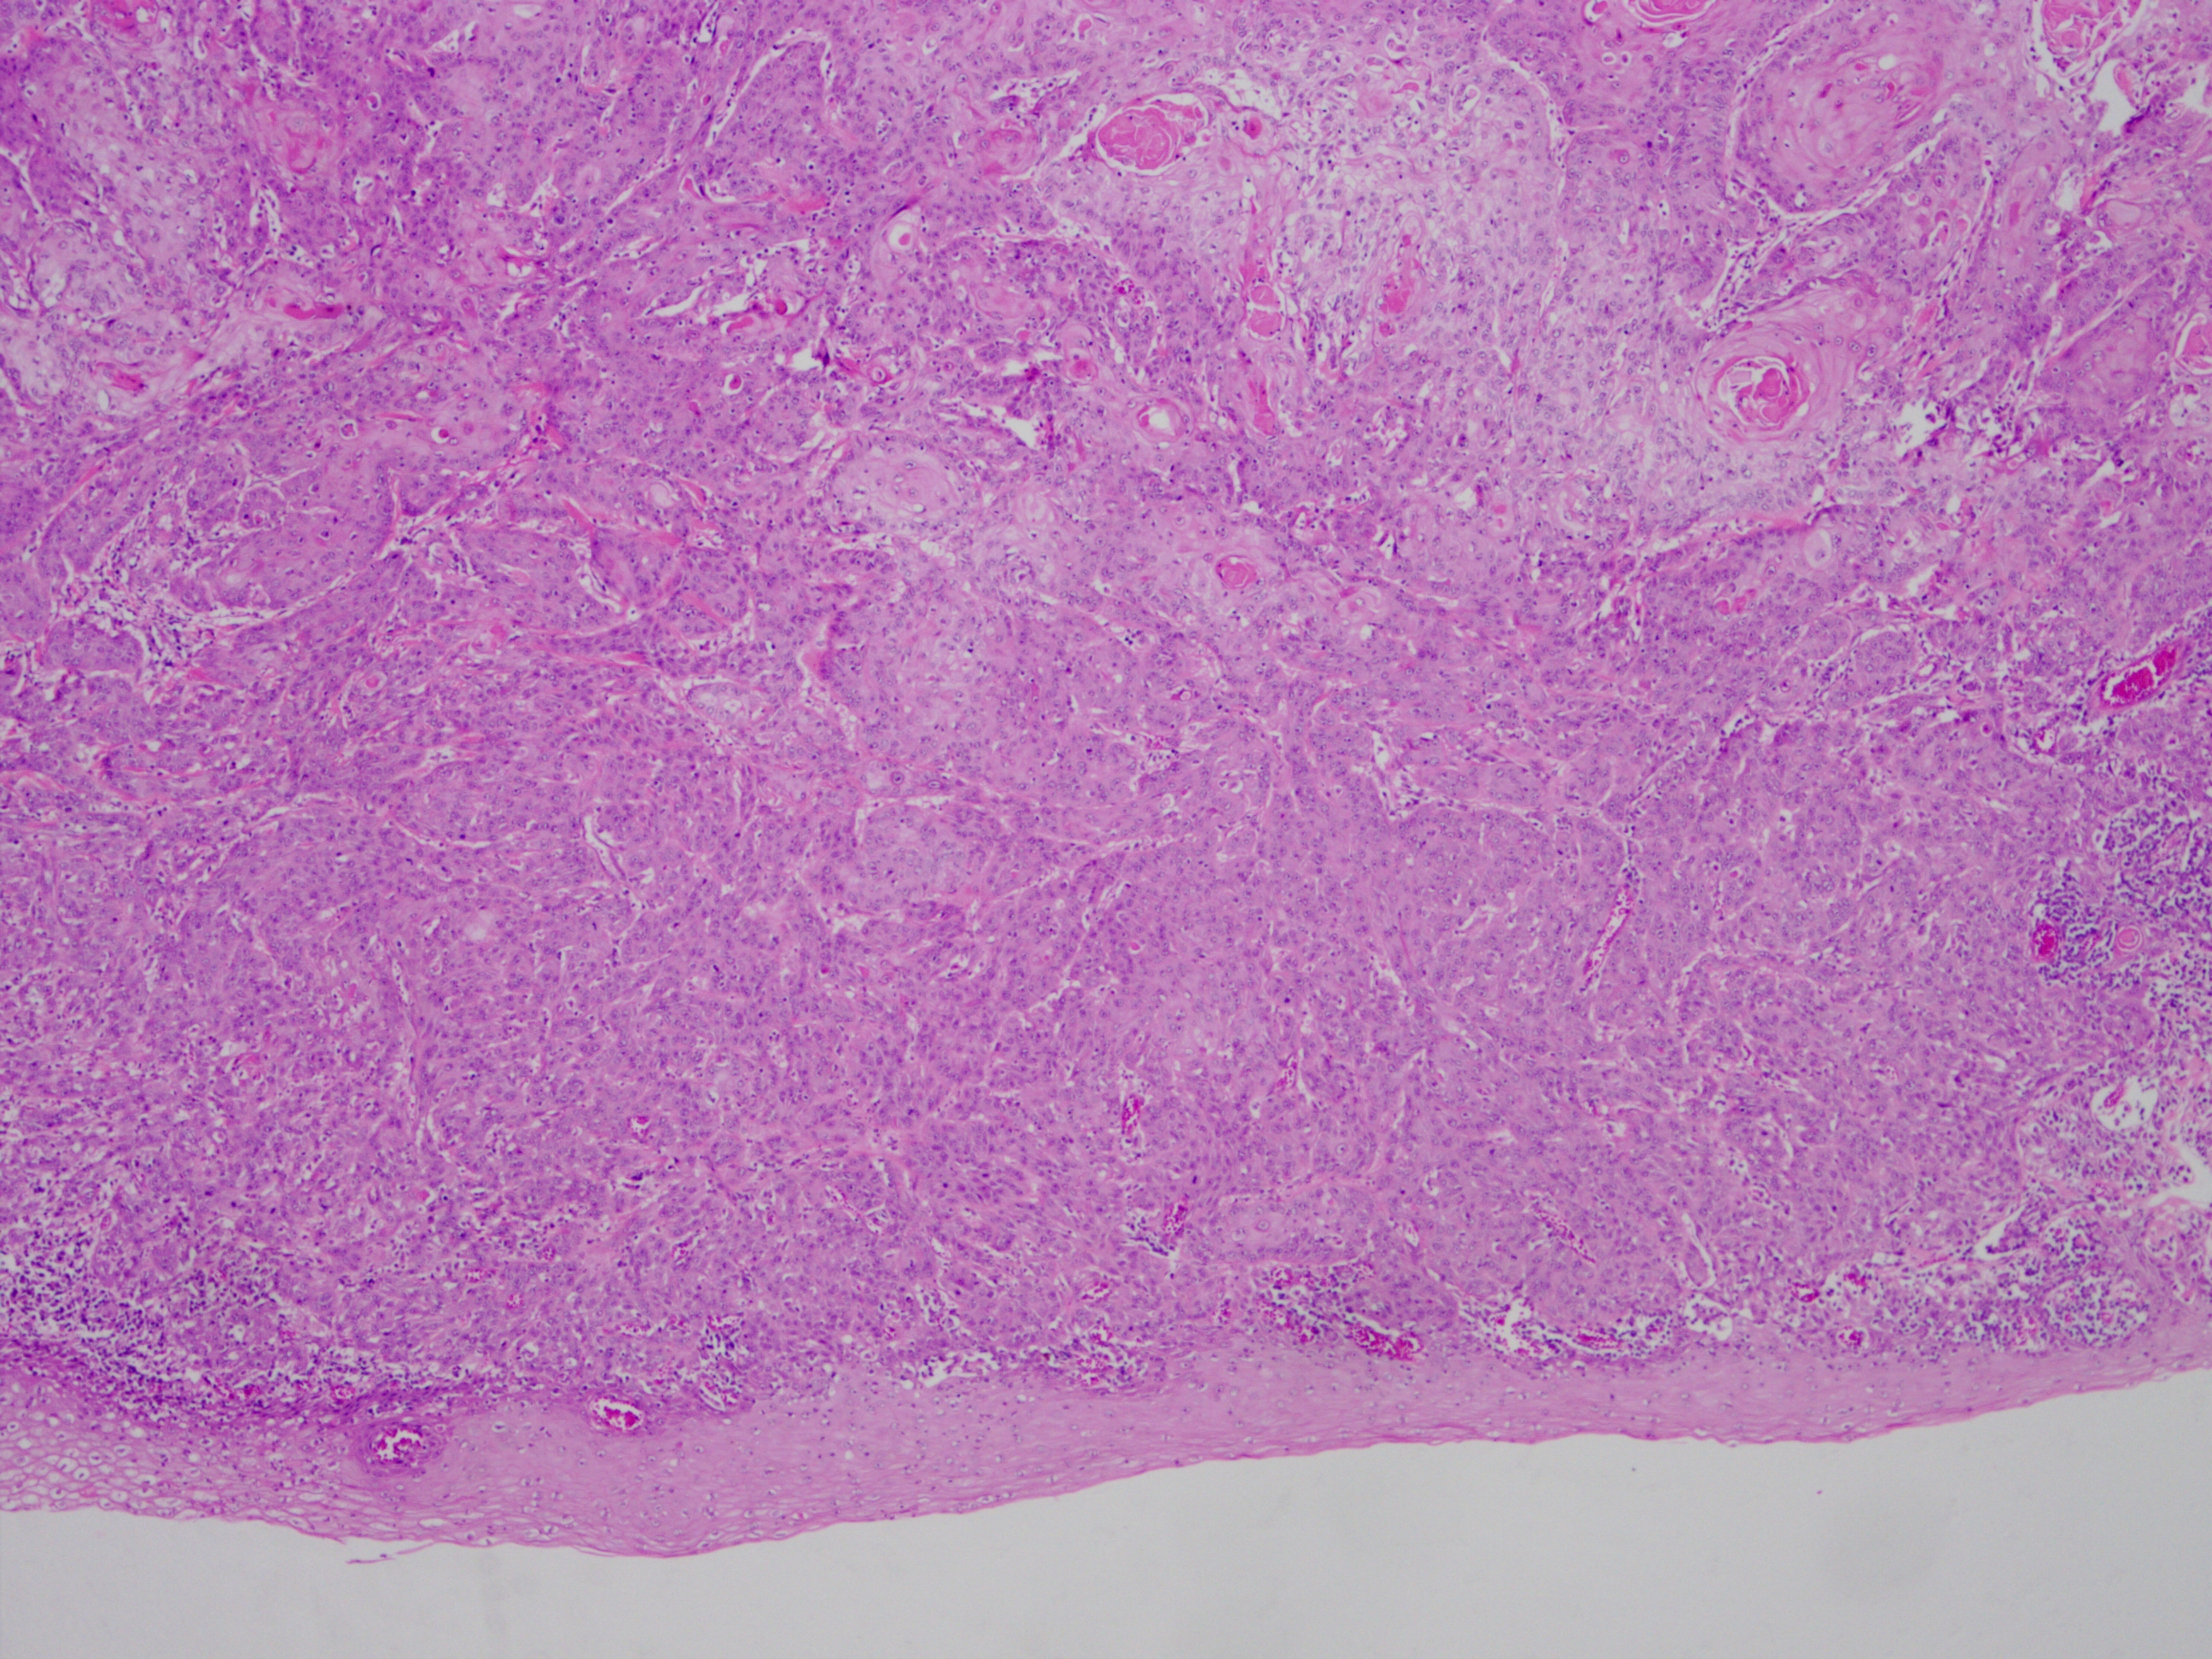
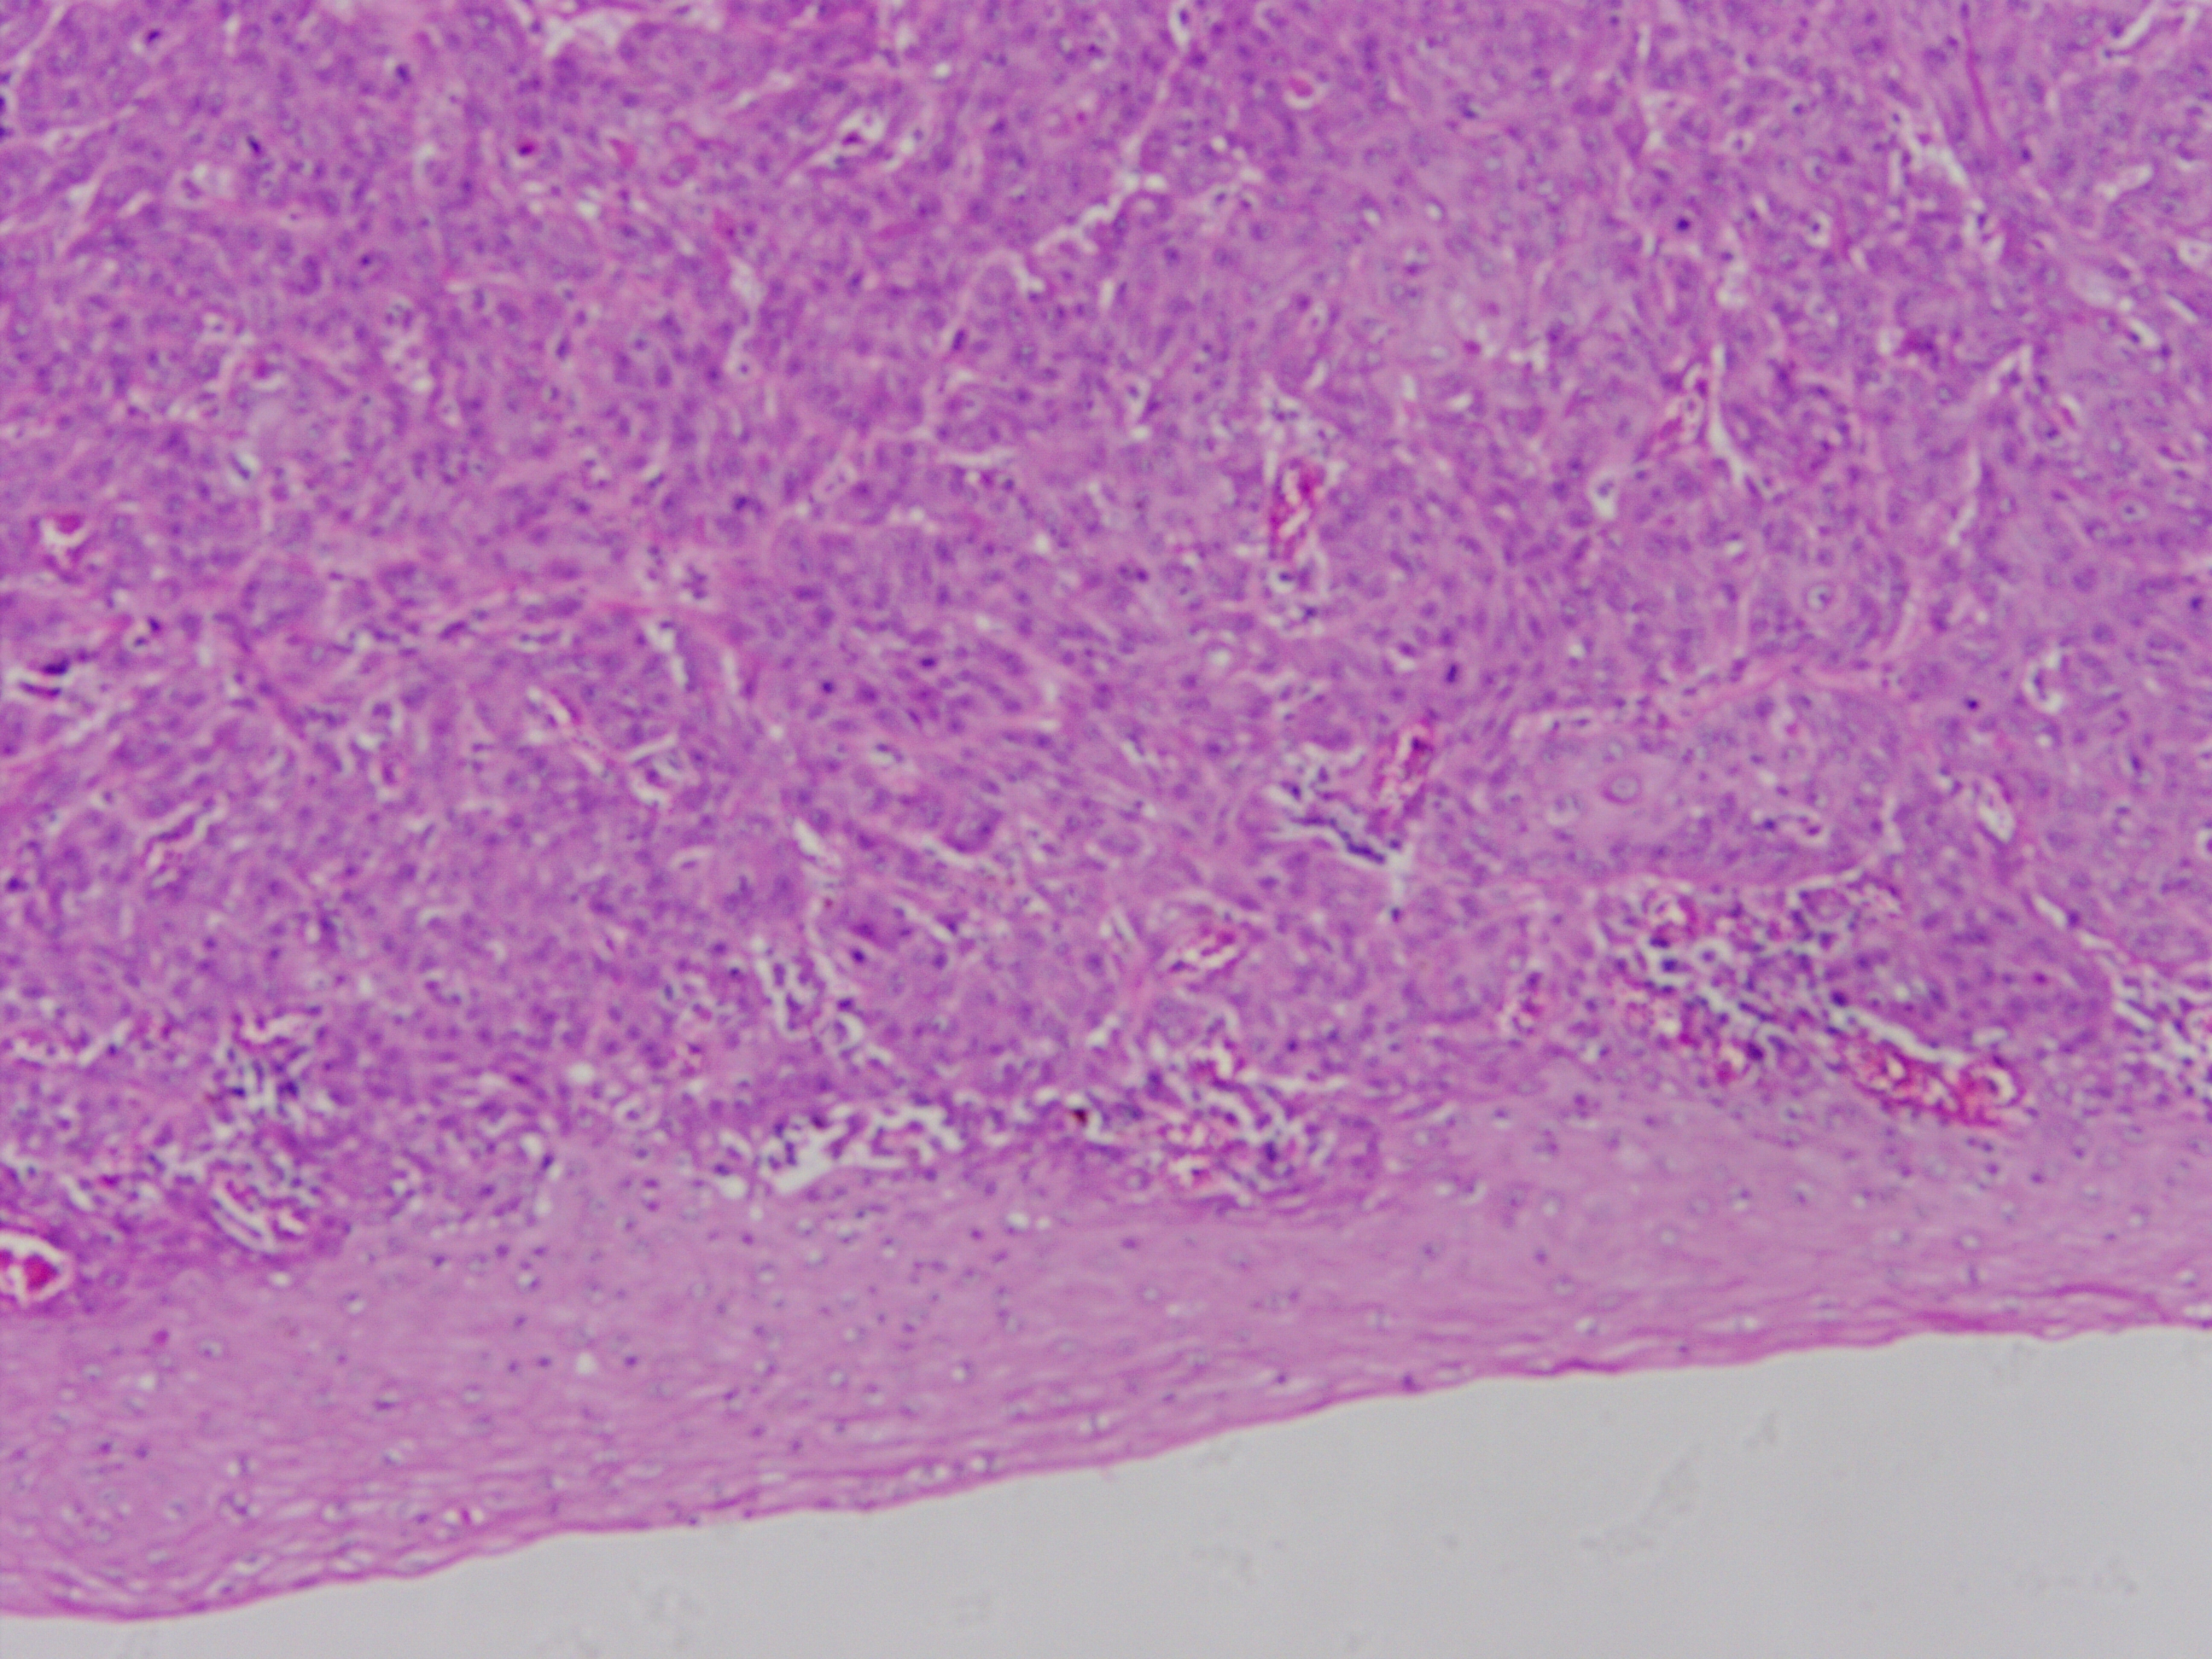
Formalin-fixed, paraffin-embedded tissue from the gingiva or jaw, stained with H&E; two microscope photos from the tumor.
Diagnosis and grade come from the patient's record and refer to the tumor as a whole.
Diagnosis: oral squamous cell carcinoma
Histologic grade: well differentiated